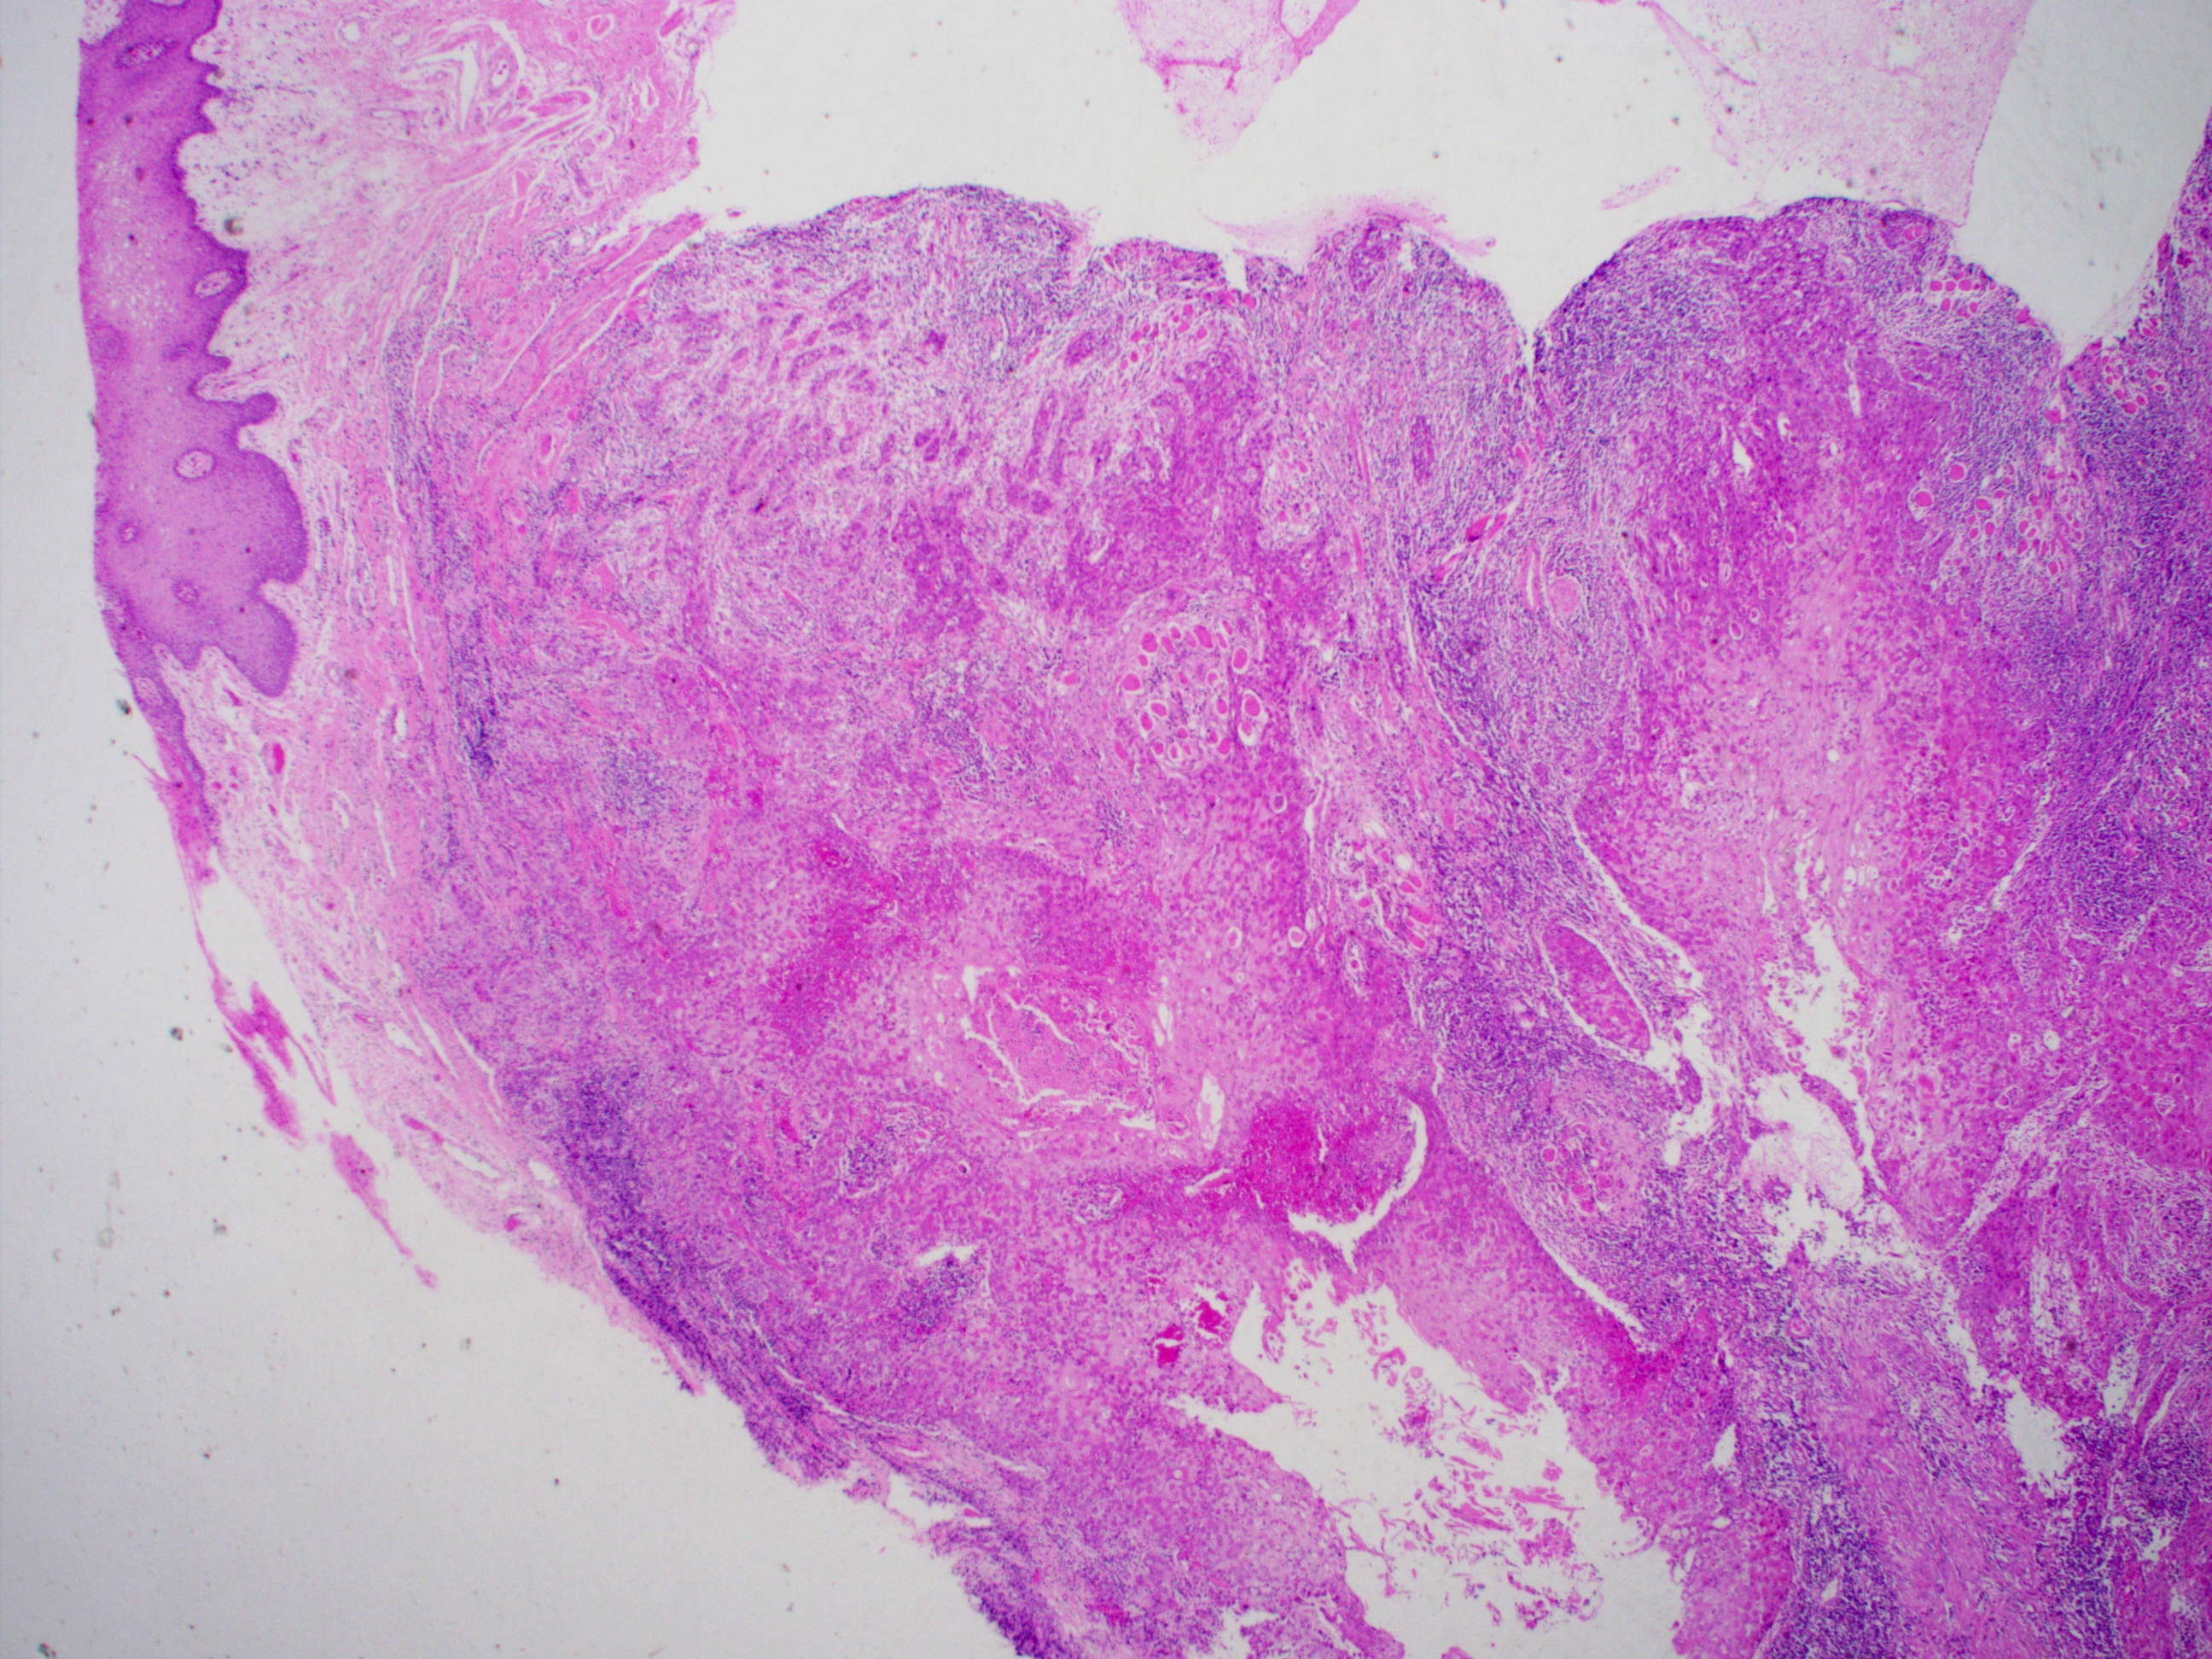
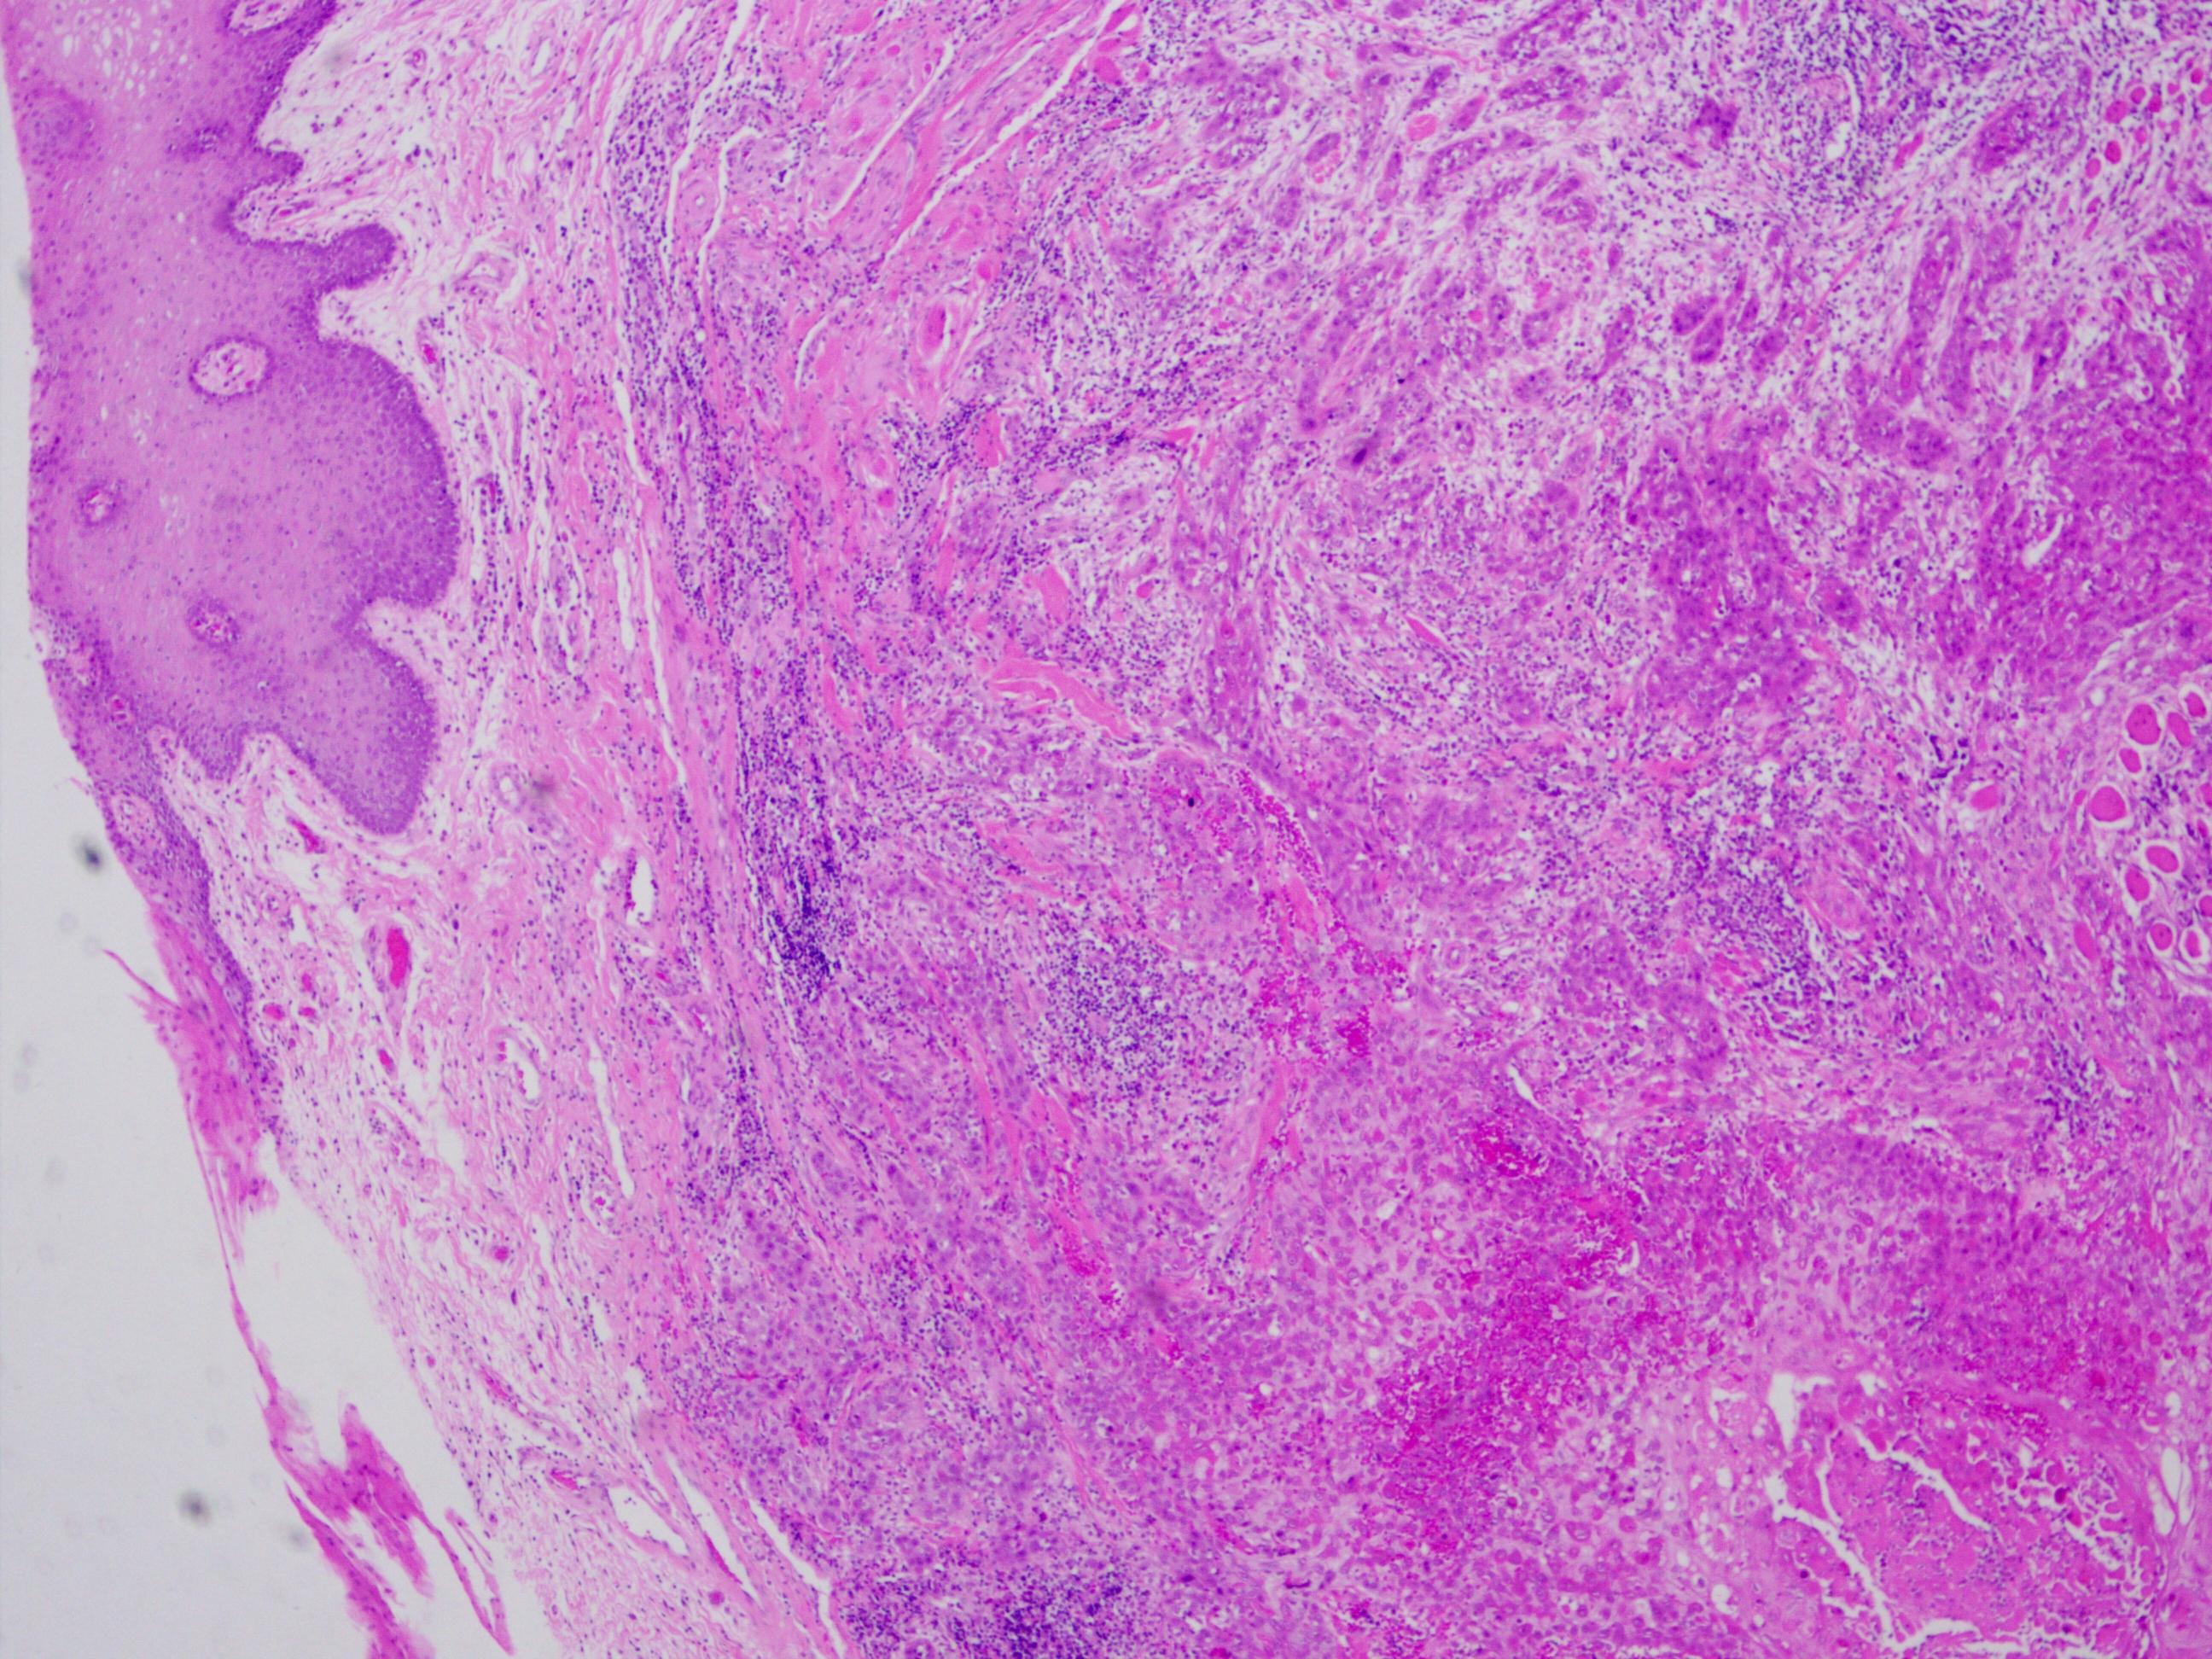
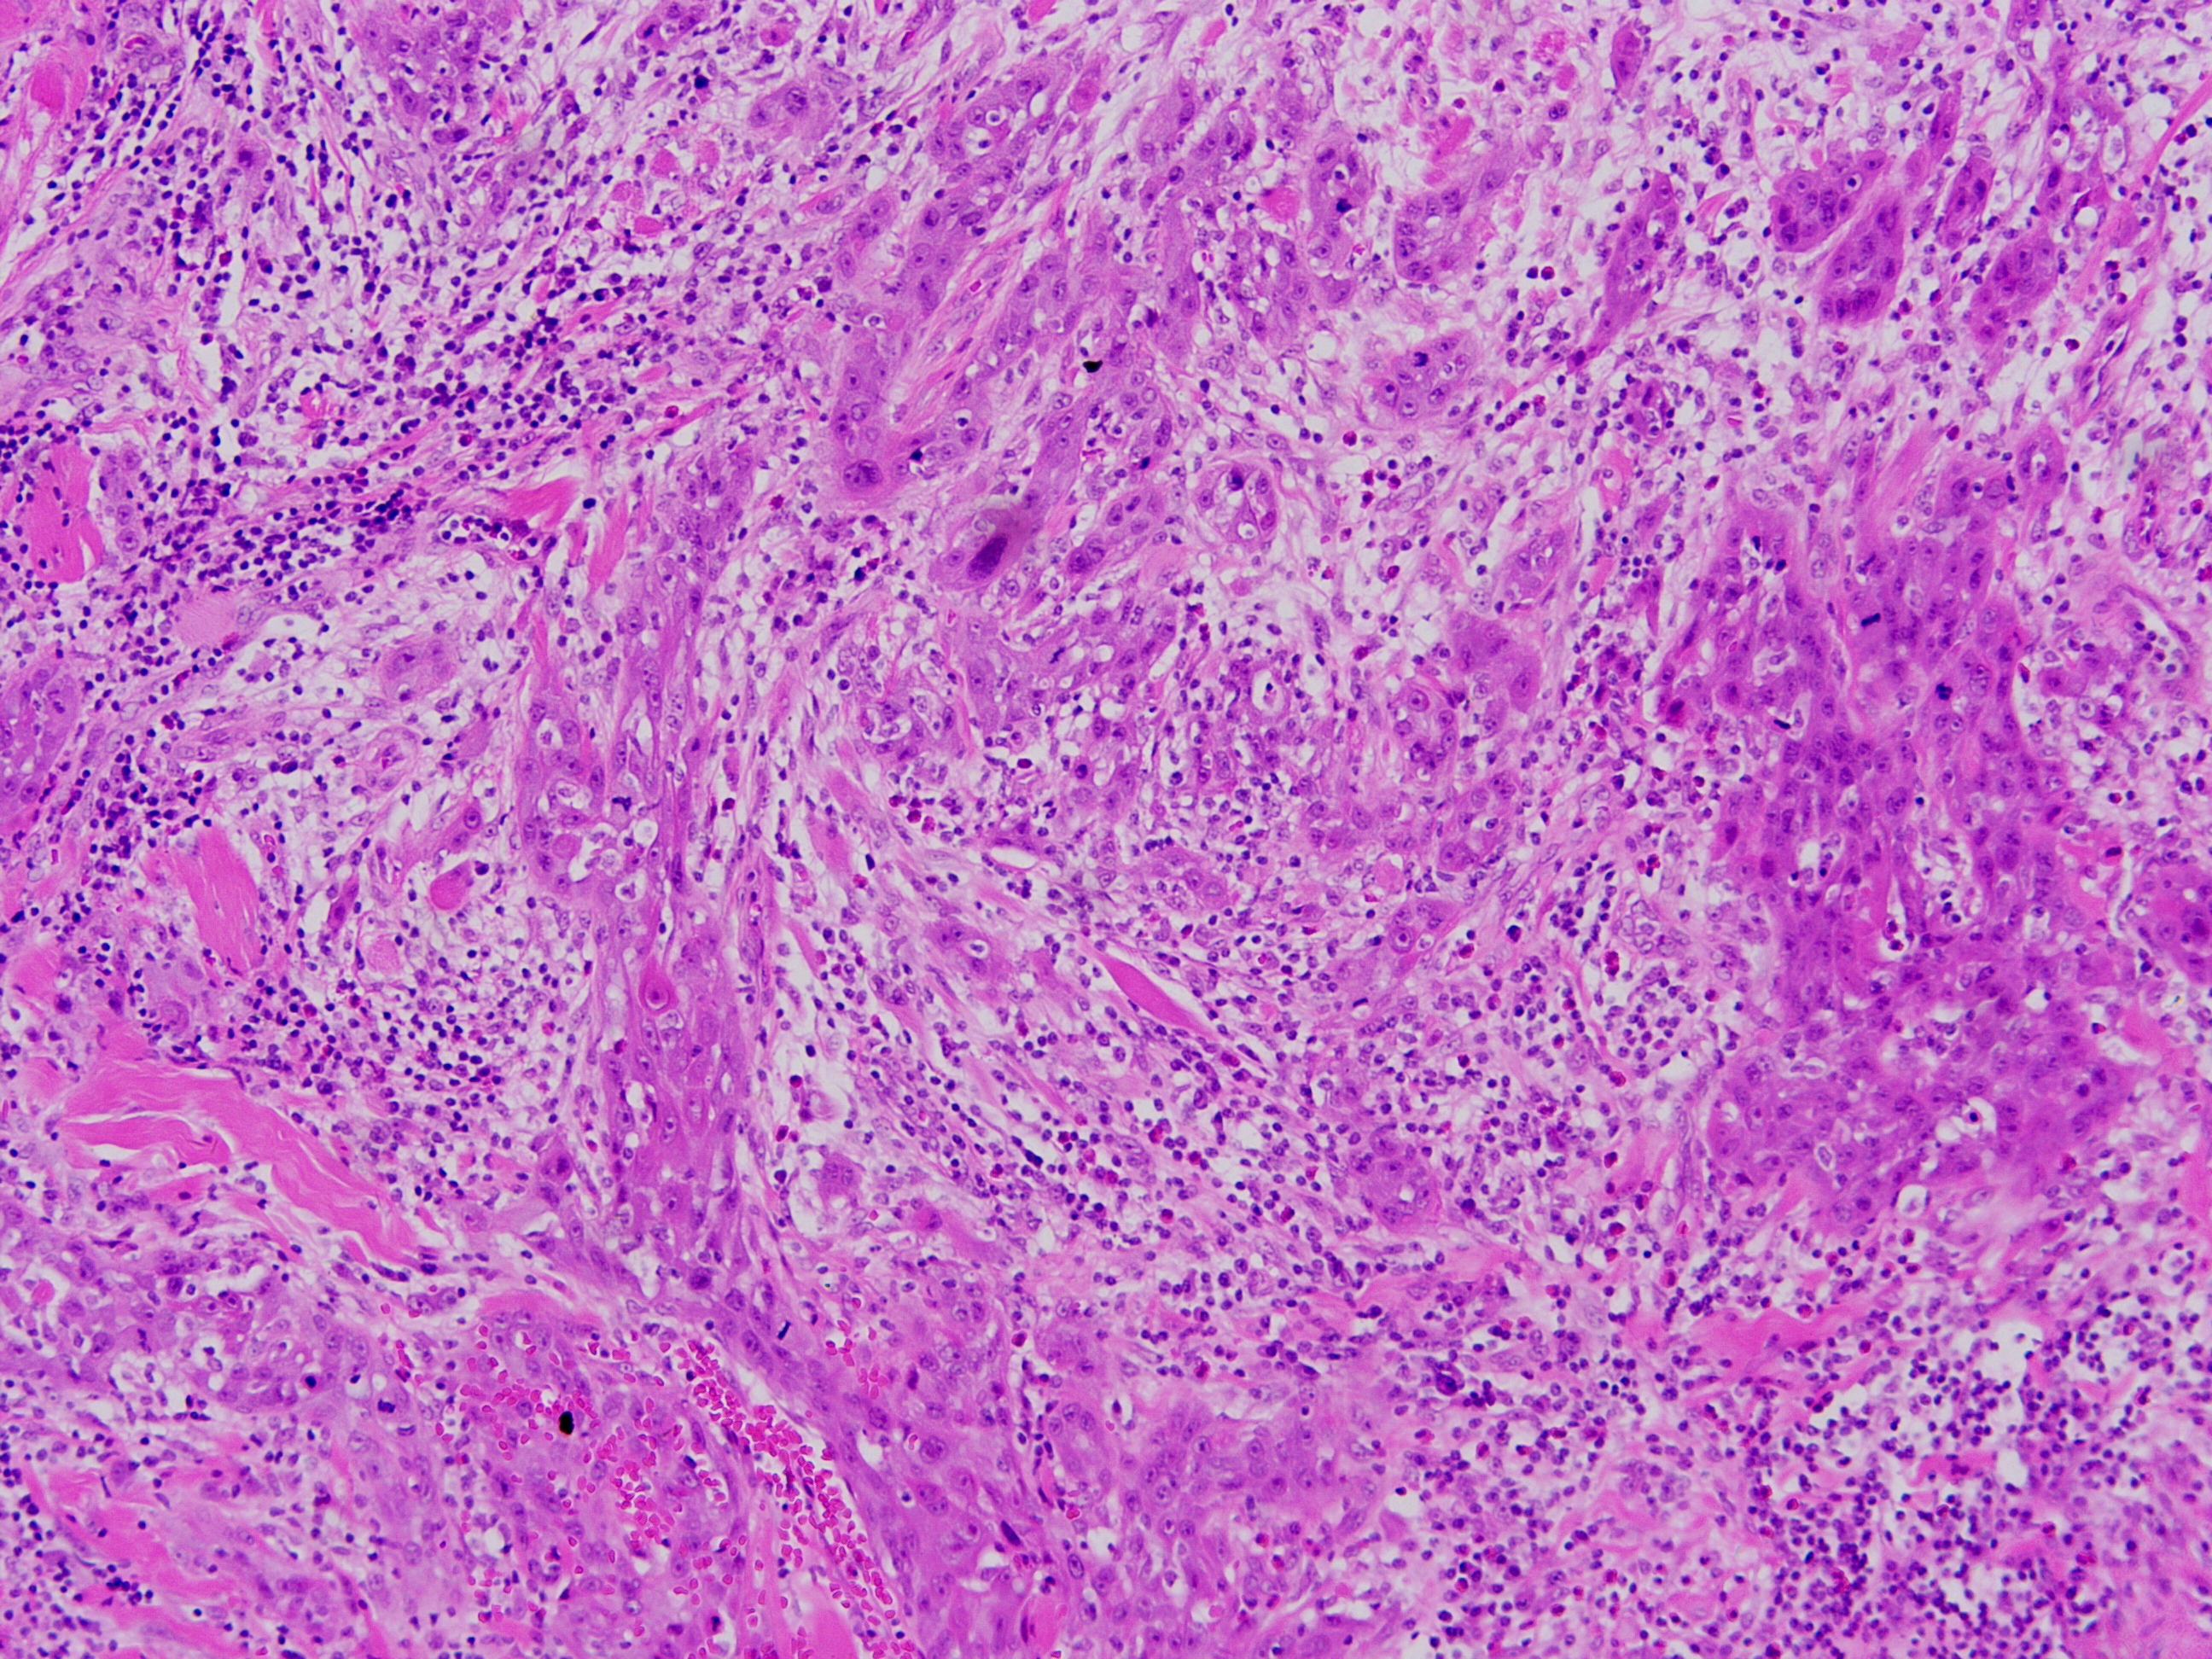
Histology of a lesion of the tongue (H&E). The pathologist photographed the lesion at ×20, ×40 and ×100, in that order.
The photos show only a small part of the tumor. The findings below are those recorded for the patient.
Diagnosis: oral squamous cell carcinoma
Tumor differentiation: poorly differentiated
Intravascular tumor emboli: yes
Perineural invasion: yes
Metastasis to head and neck lymph nodes: yes
Surgical margin: clear of tumor